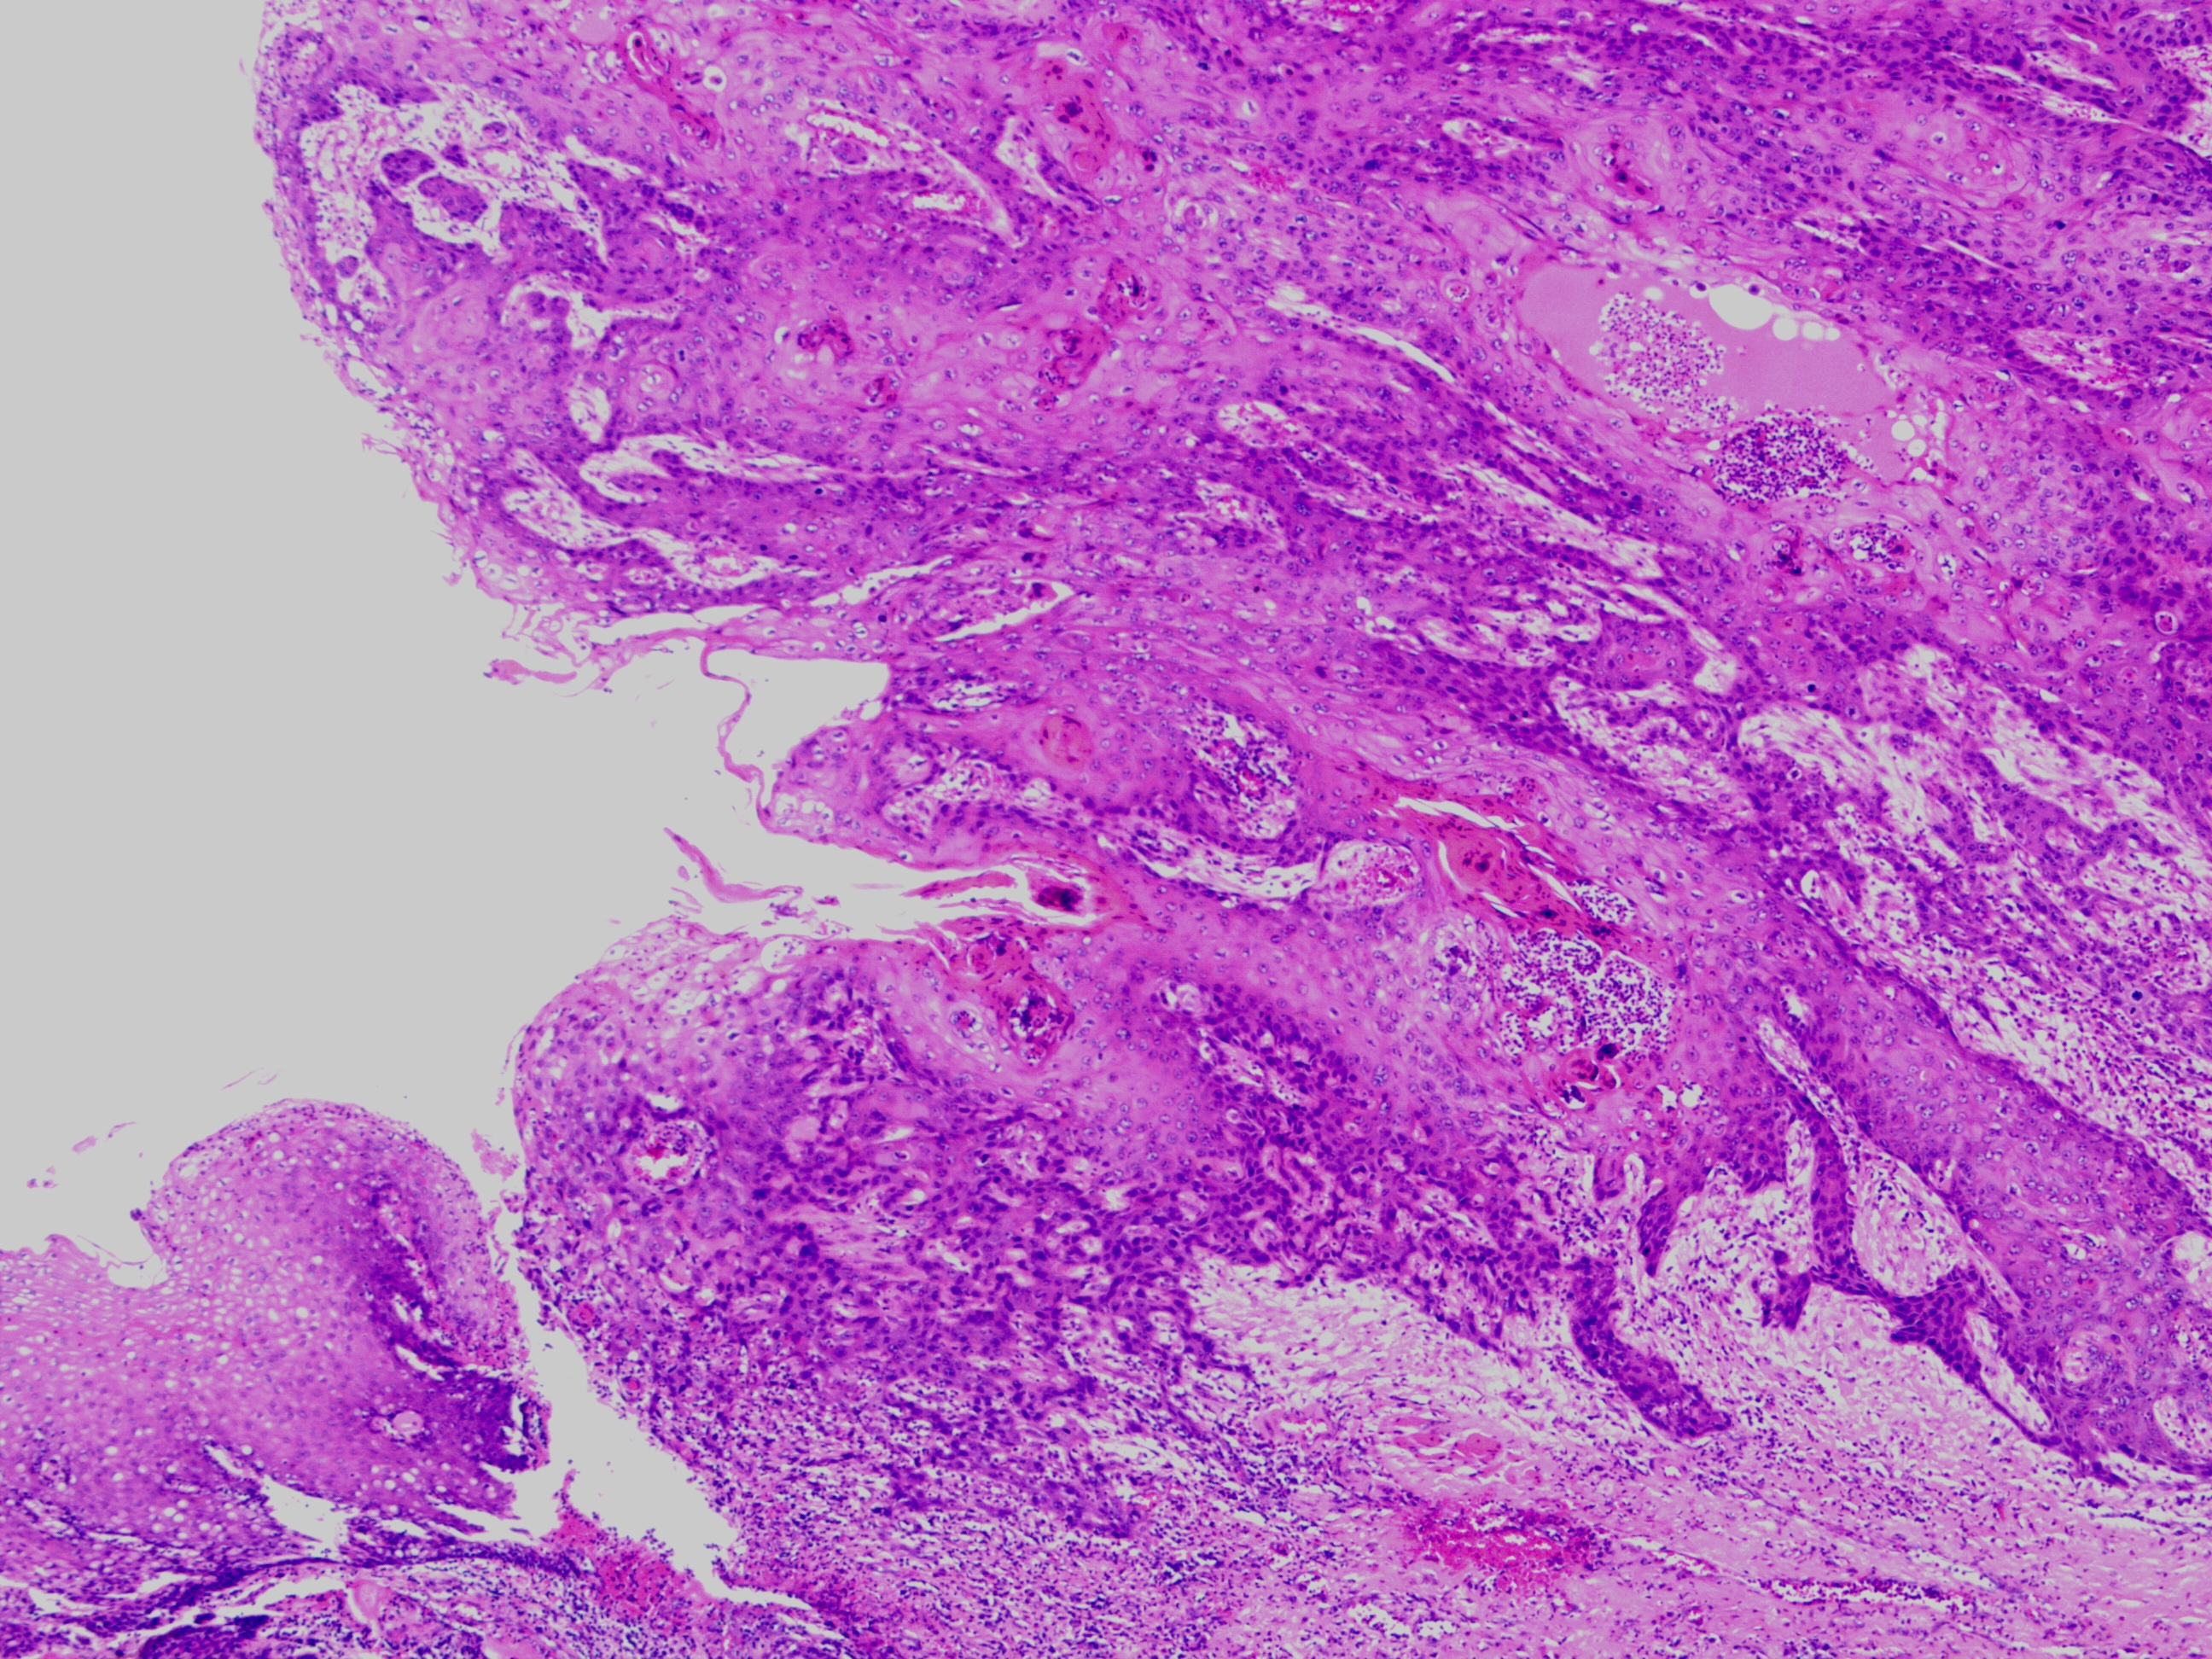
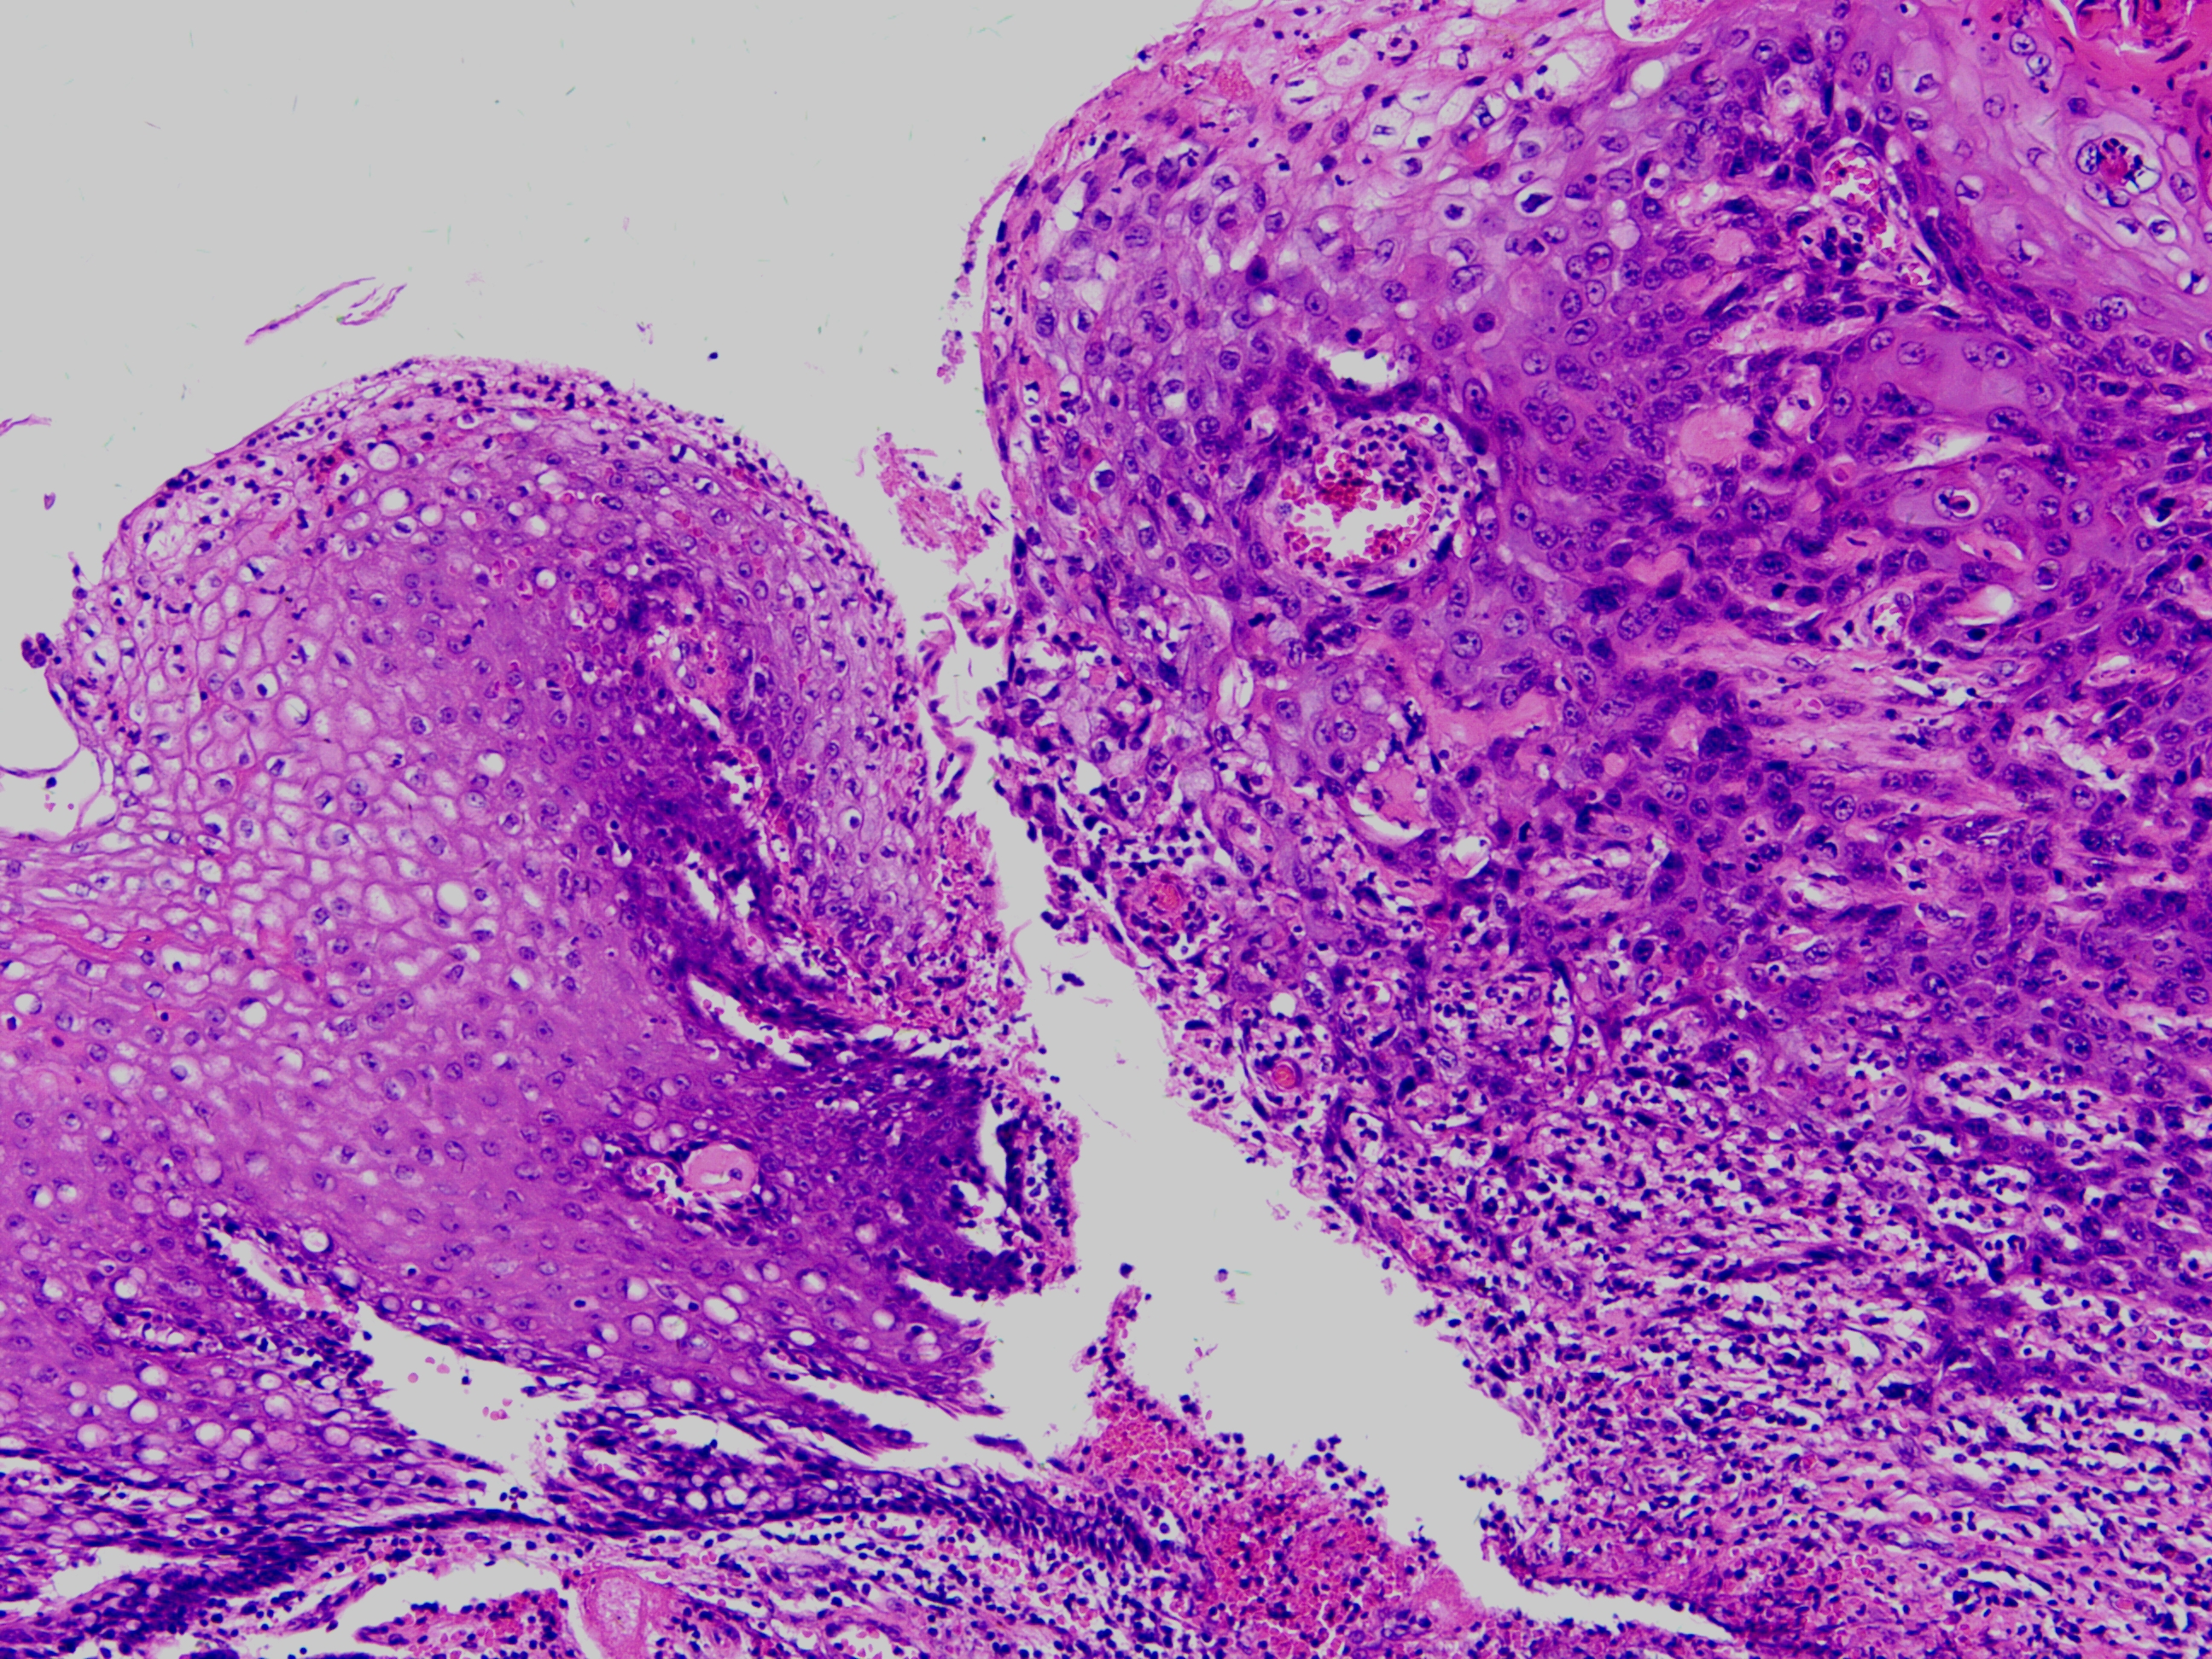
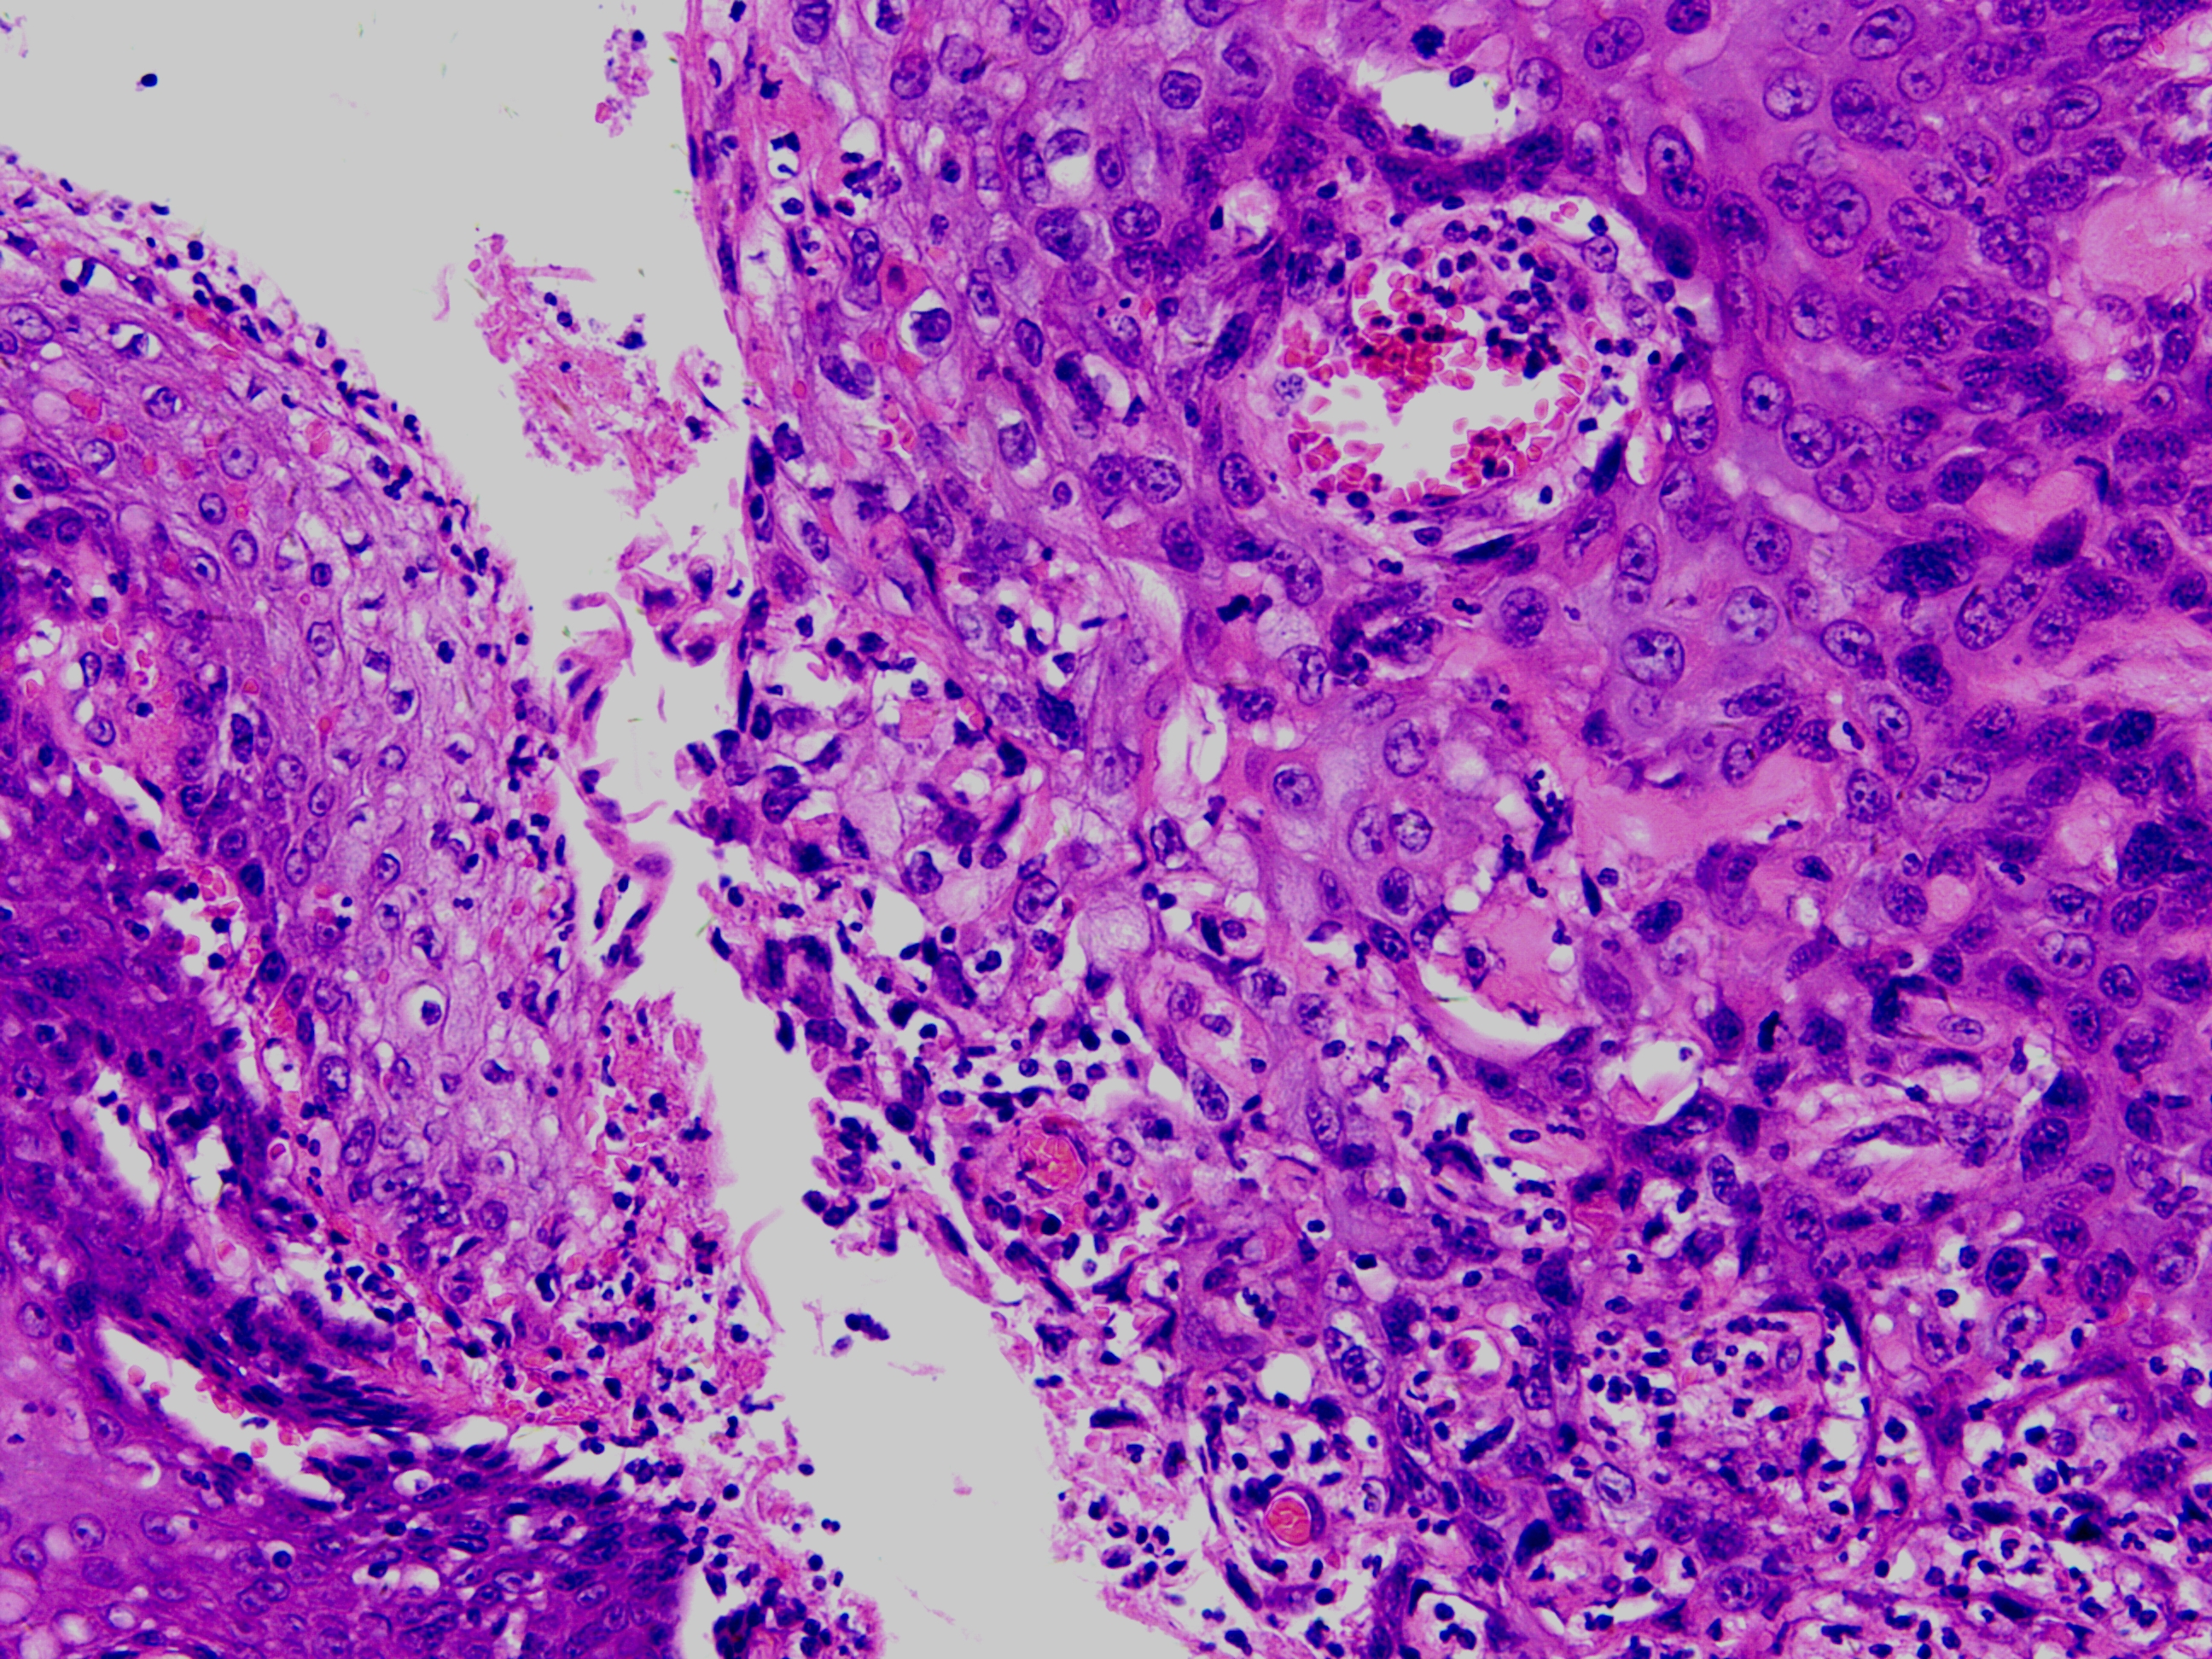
H&E-stained tissue from a patient who had surgery for a lesion of the gingiva or jaw. The photos show the lesion using 4x, 10x and 20x objectives, in that order.
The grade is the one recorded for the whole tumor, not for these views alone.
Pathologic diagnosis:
Moderately differentiated squamous cell carcinoma (G2).